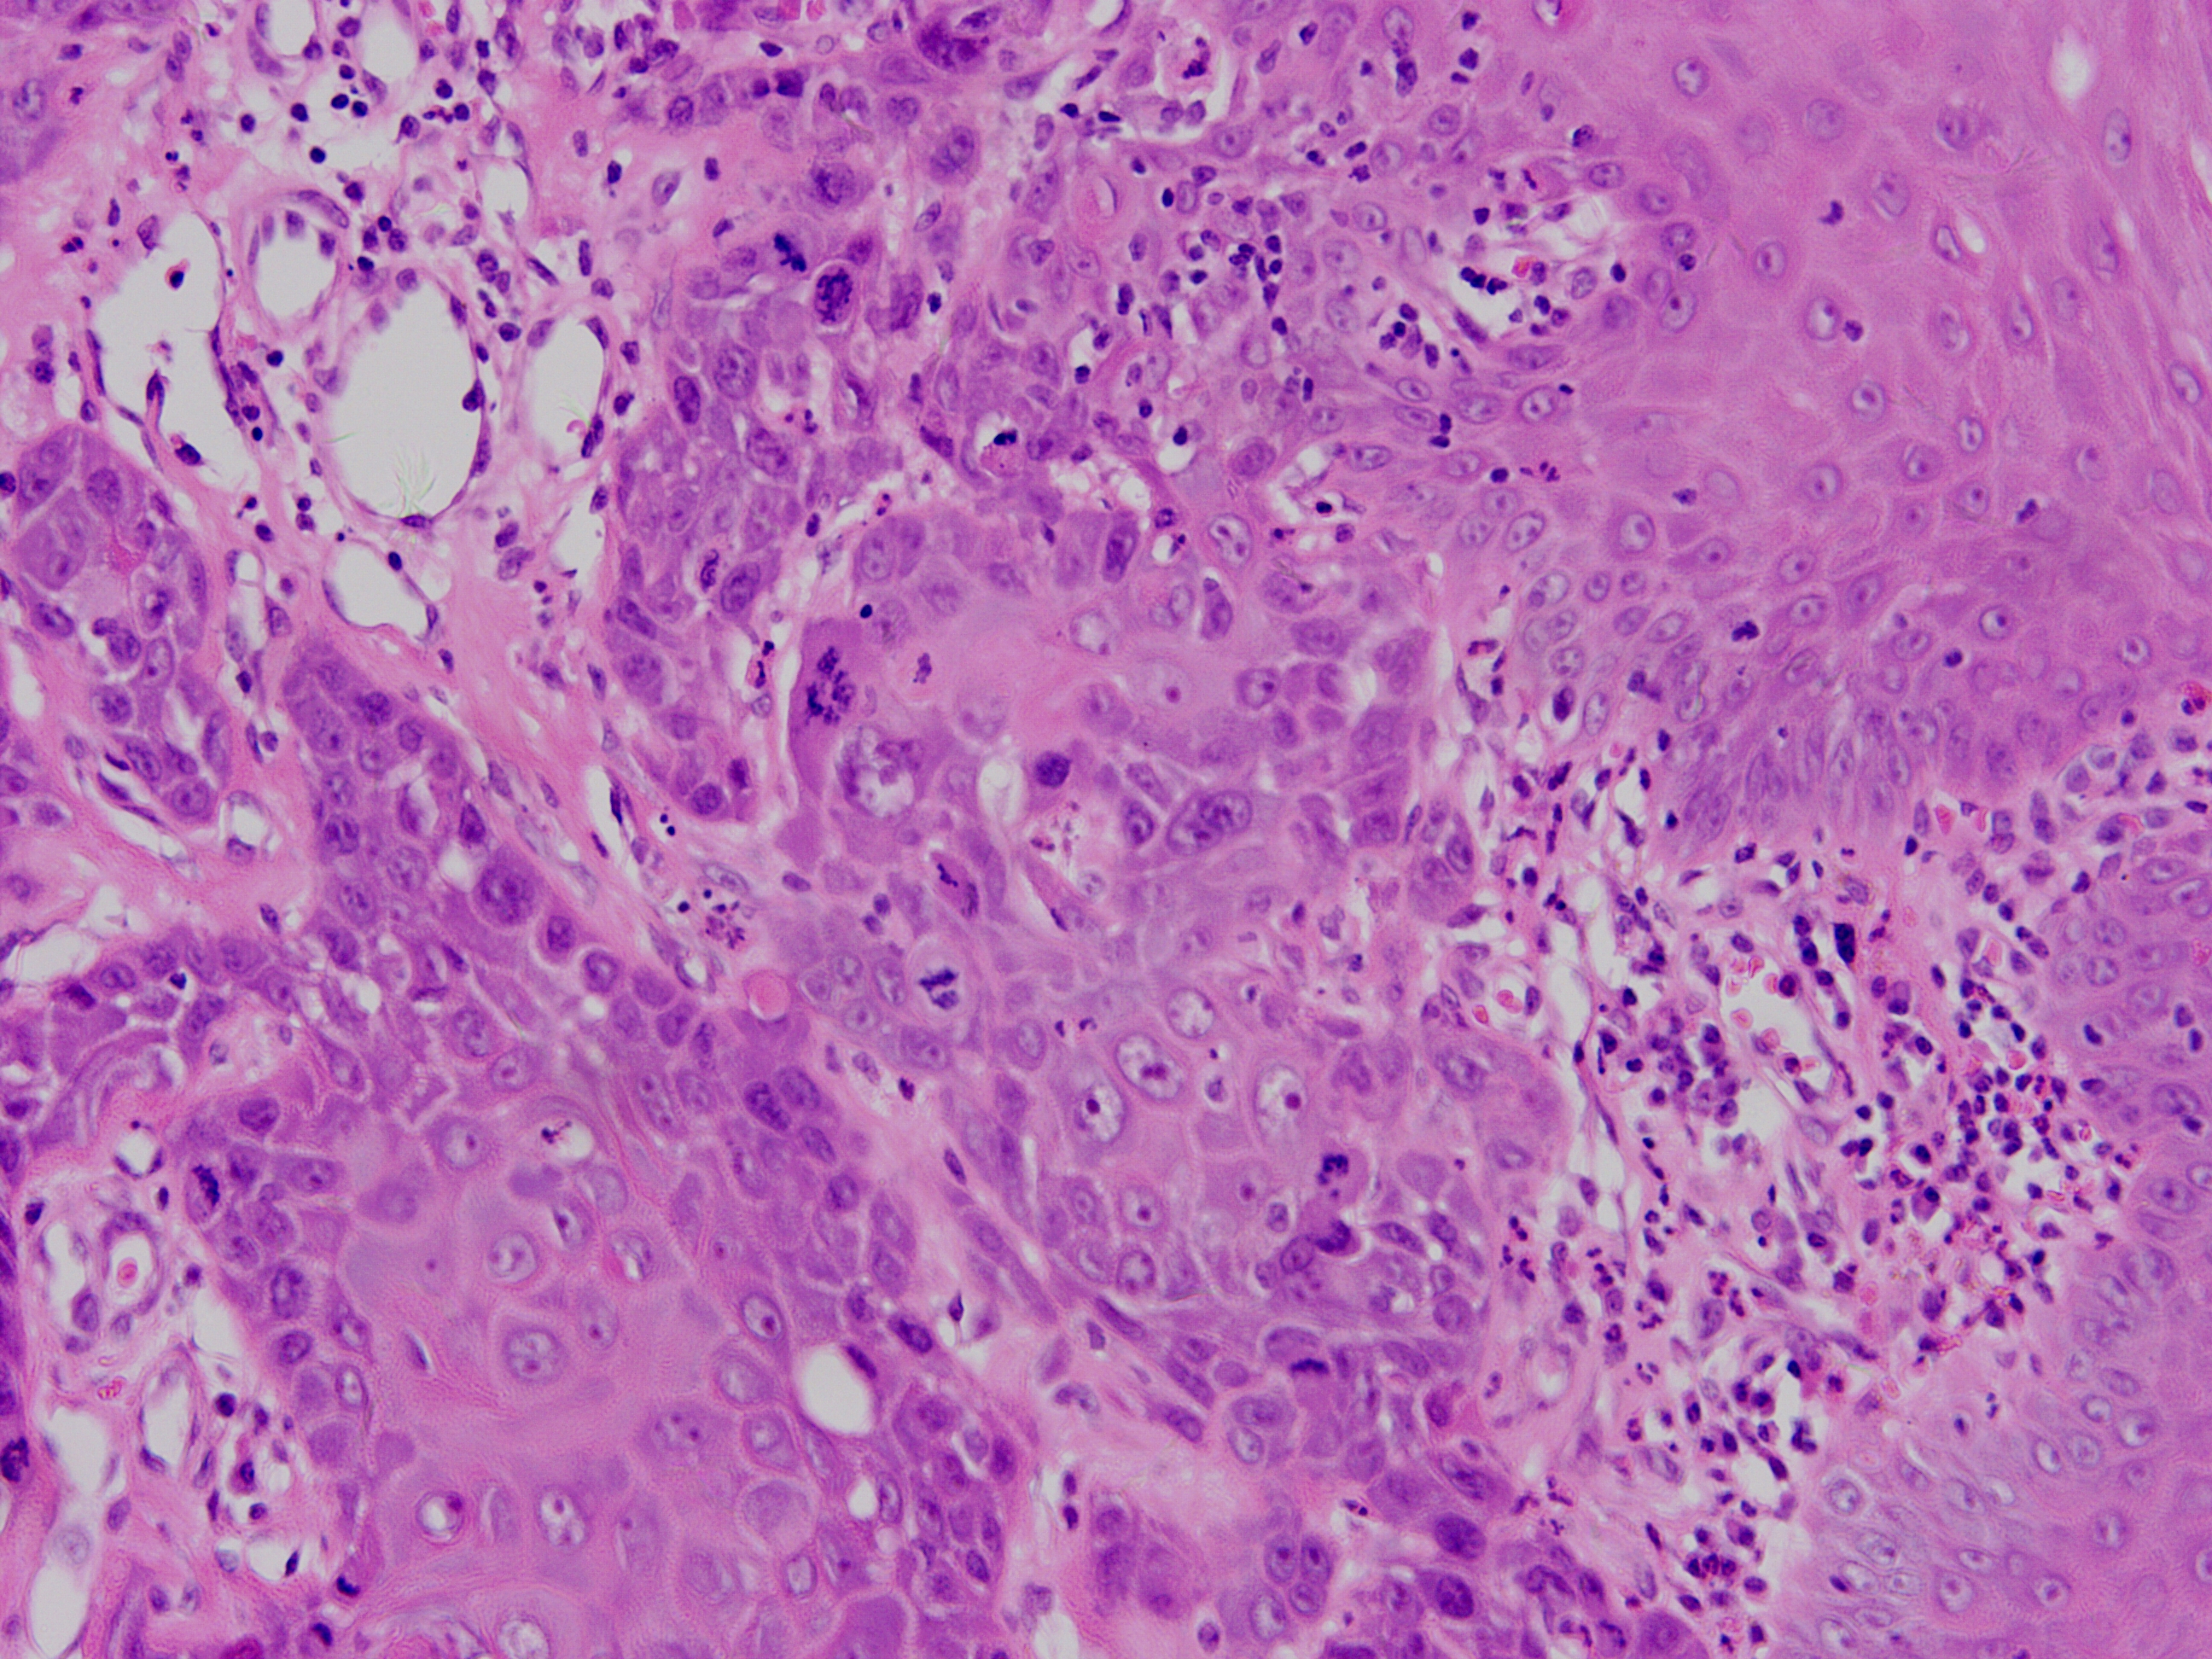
Image 1: H&E stain, original magnification ×200.
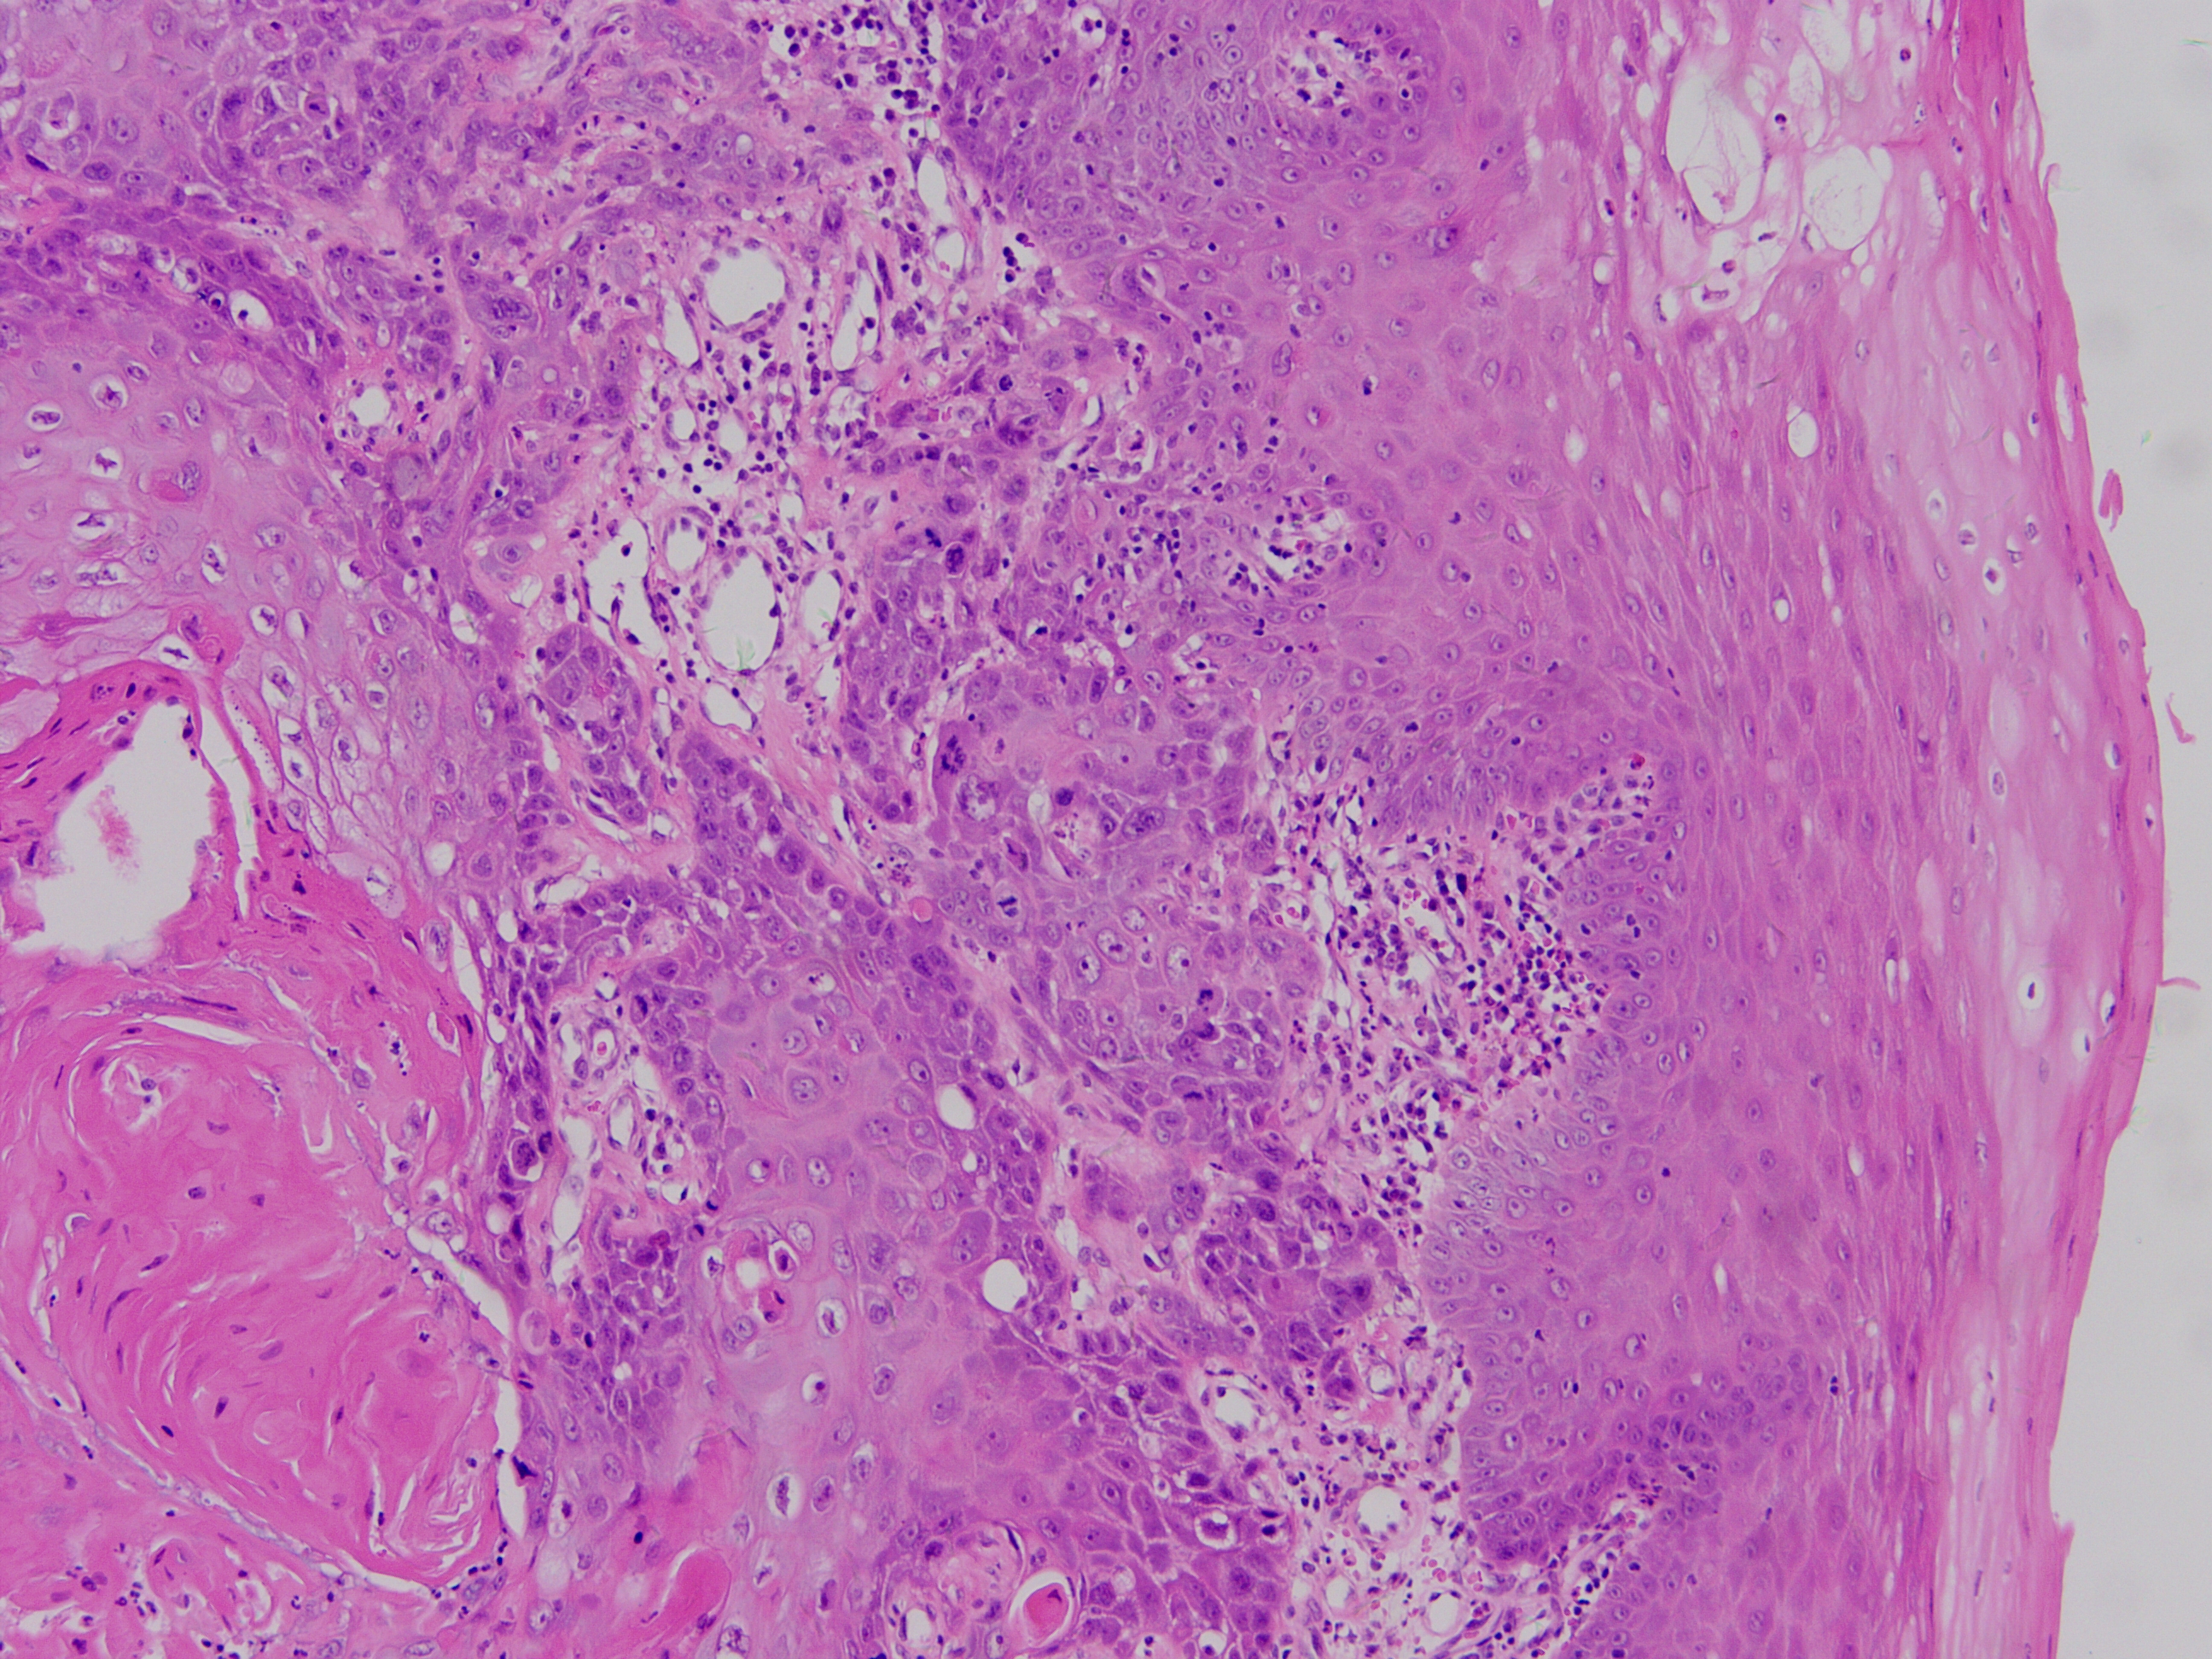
Image 2: H&E stain, original magnification ×100.
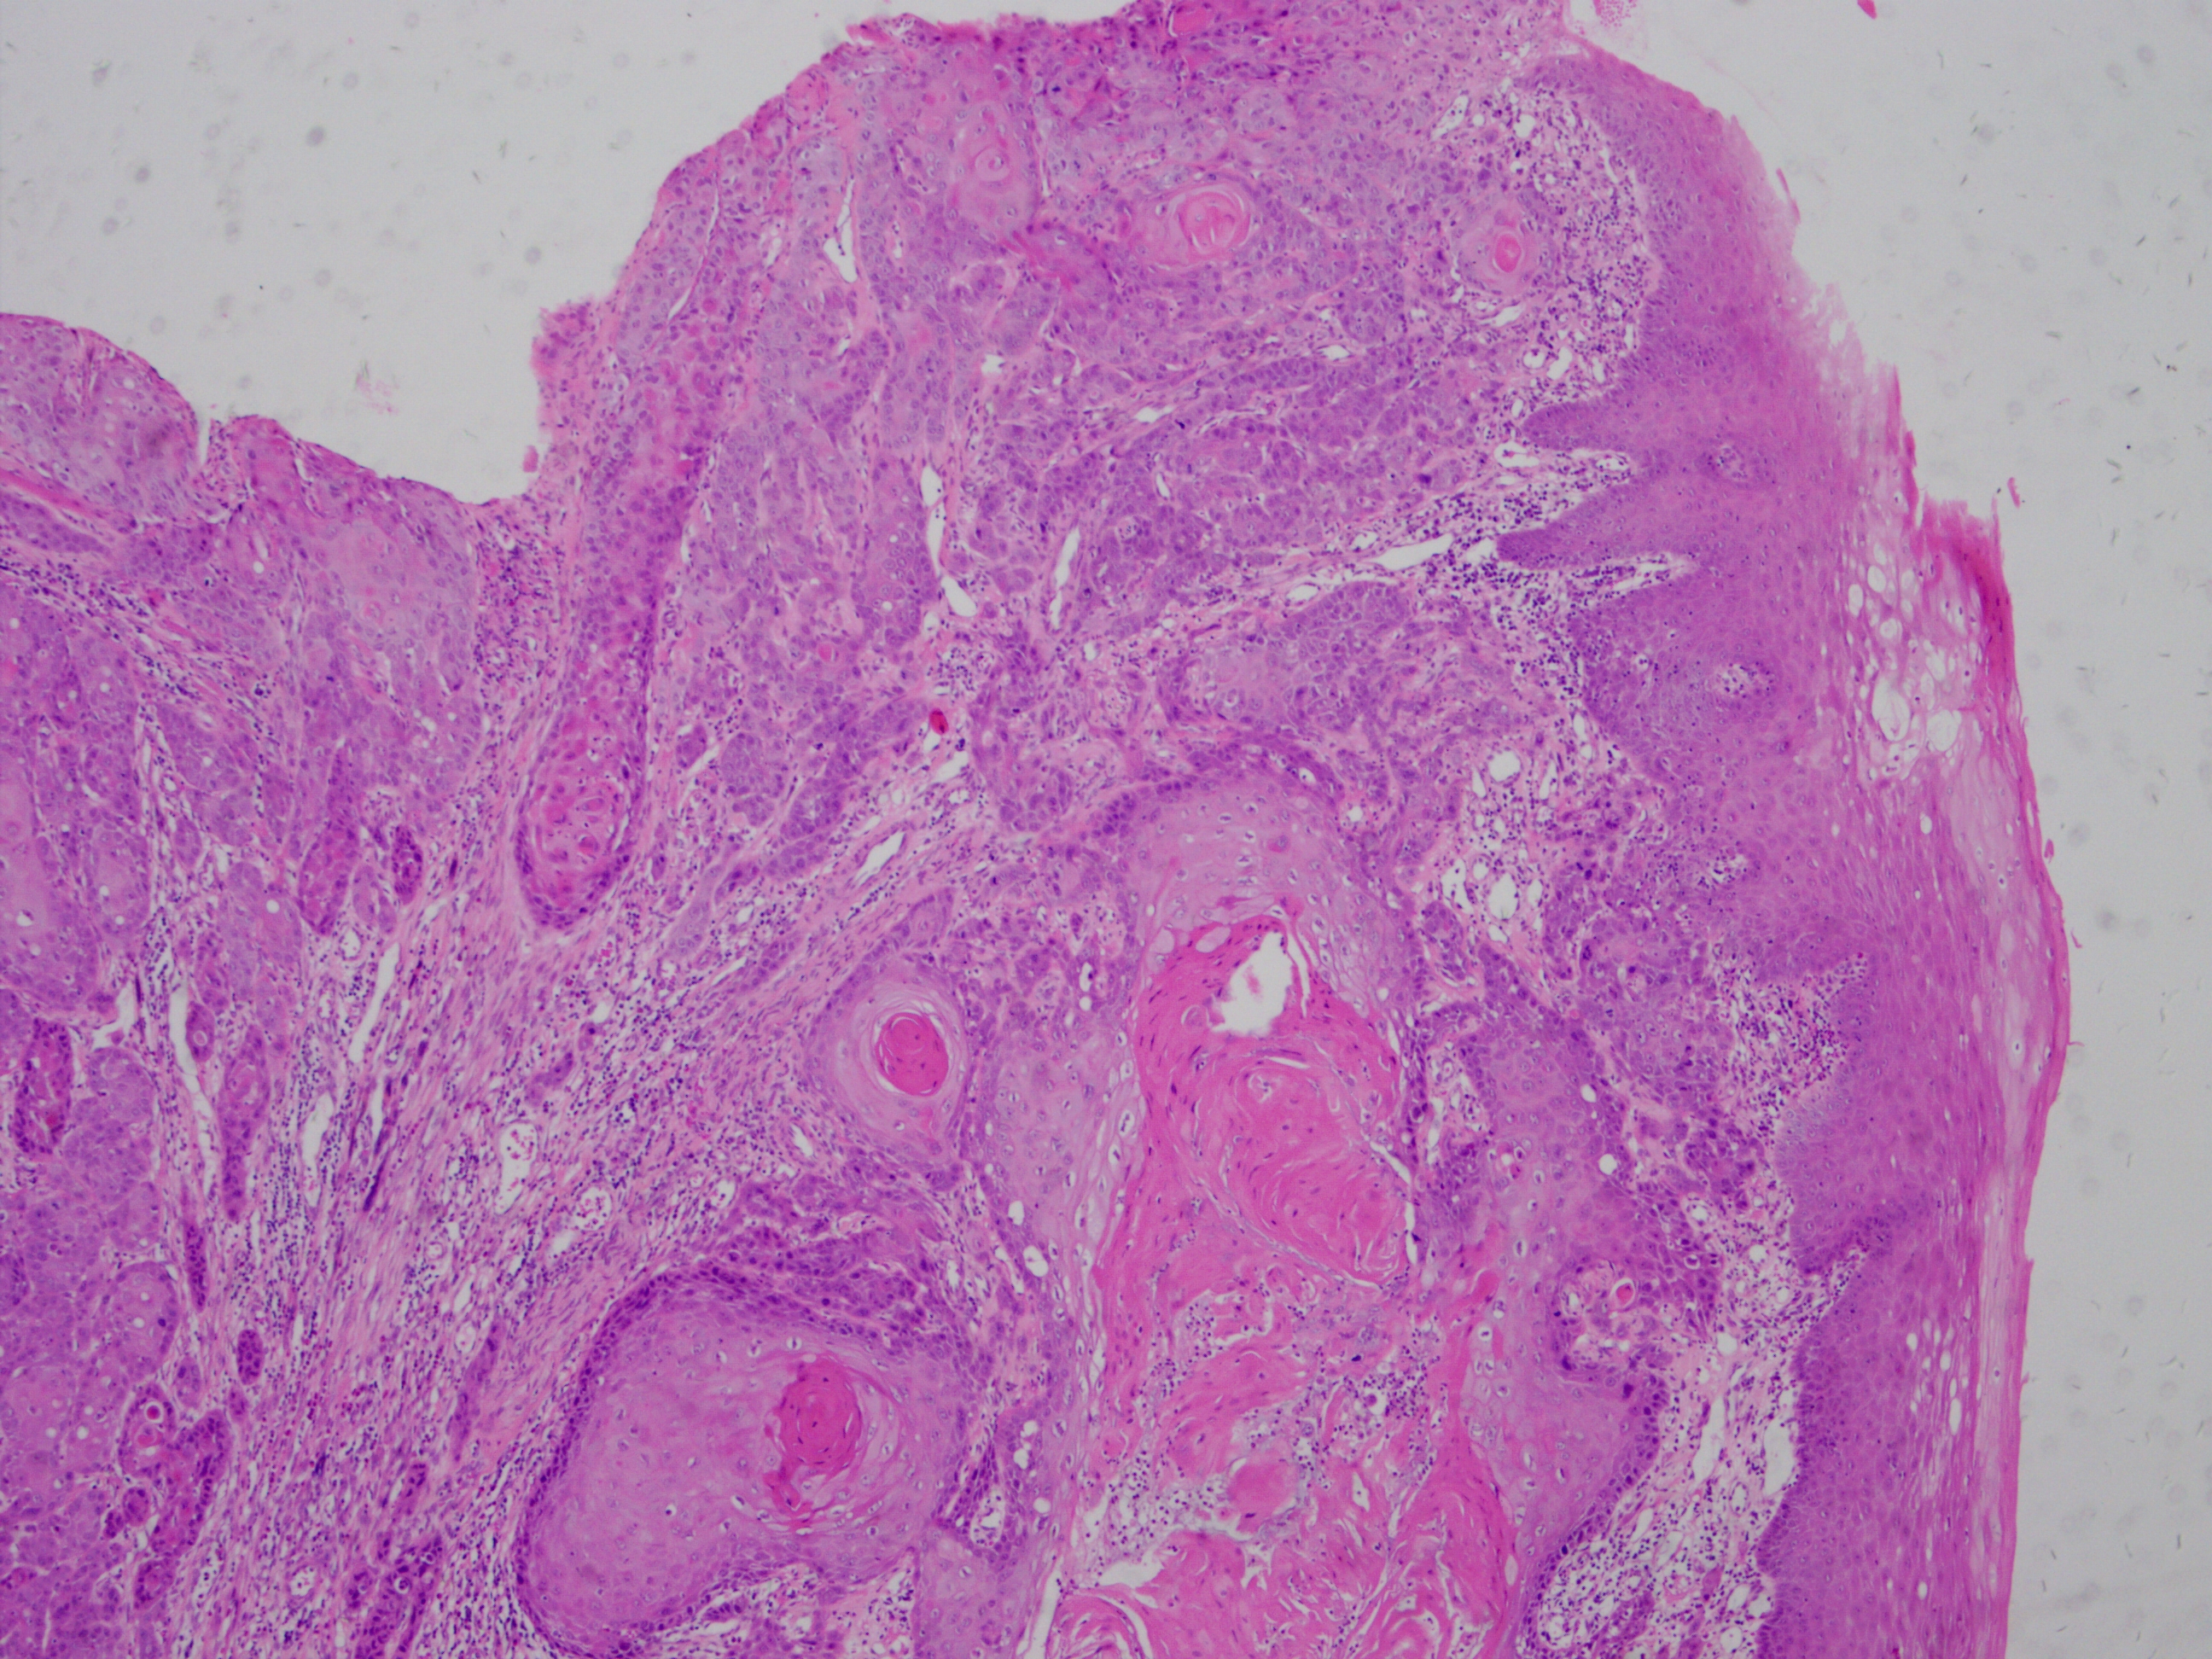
Image 3: H&E stain, original magnification ×40.
Histology of a lesion of the tongue (H&E). The pathologist photographed the lesion.
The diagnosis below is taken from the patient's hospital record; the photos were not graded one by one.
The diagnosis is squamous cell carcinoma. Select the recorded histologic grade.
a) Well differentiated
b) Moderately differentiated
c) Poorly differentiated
Moderately differentiated (option b).